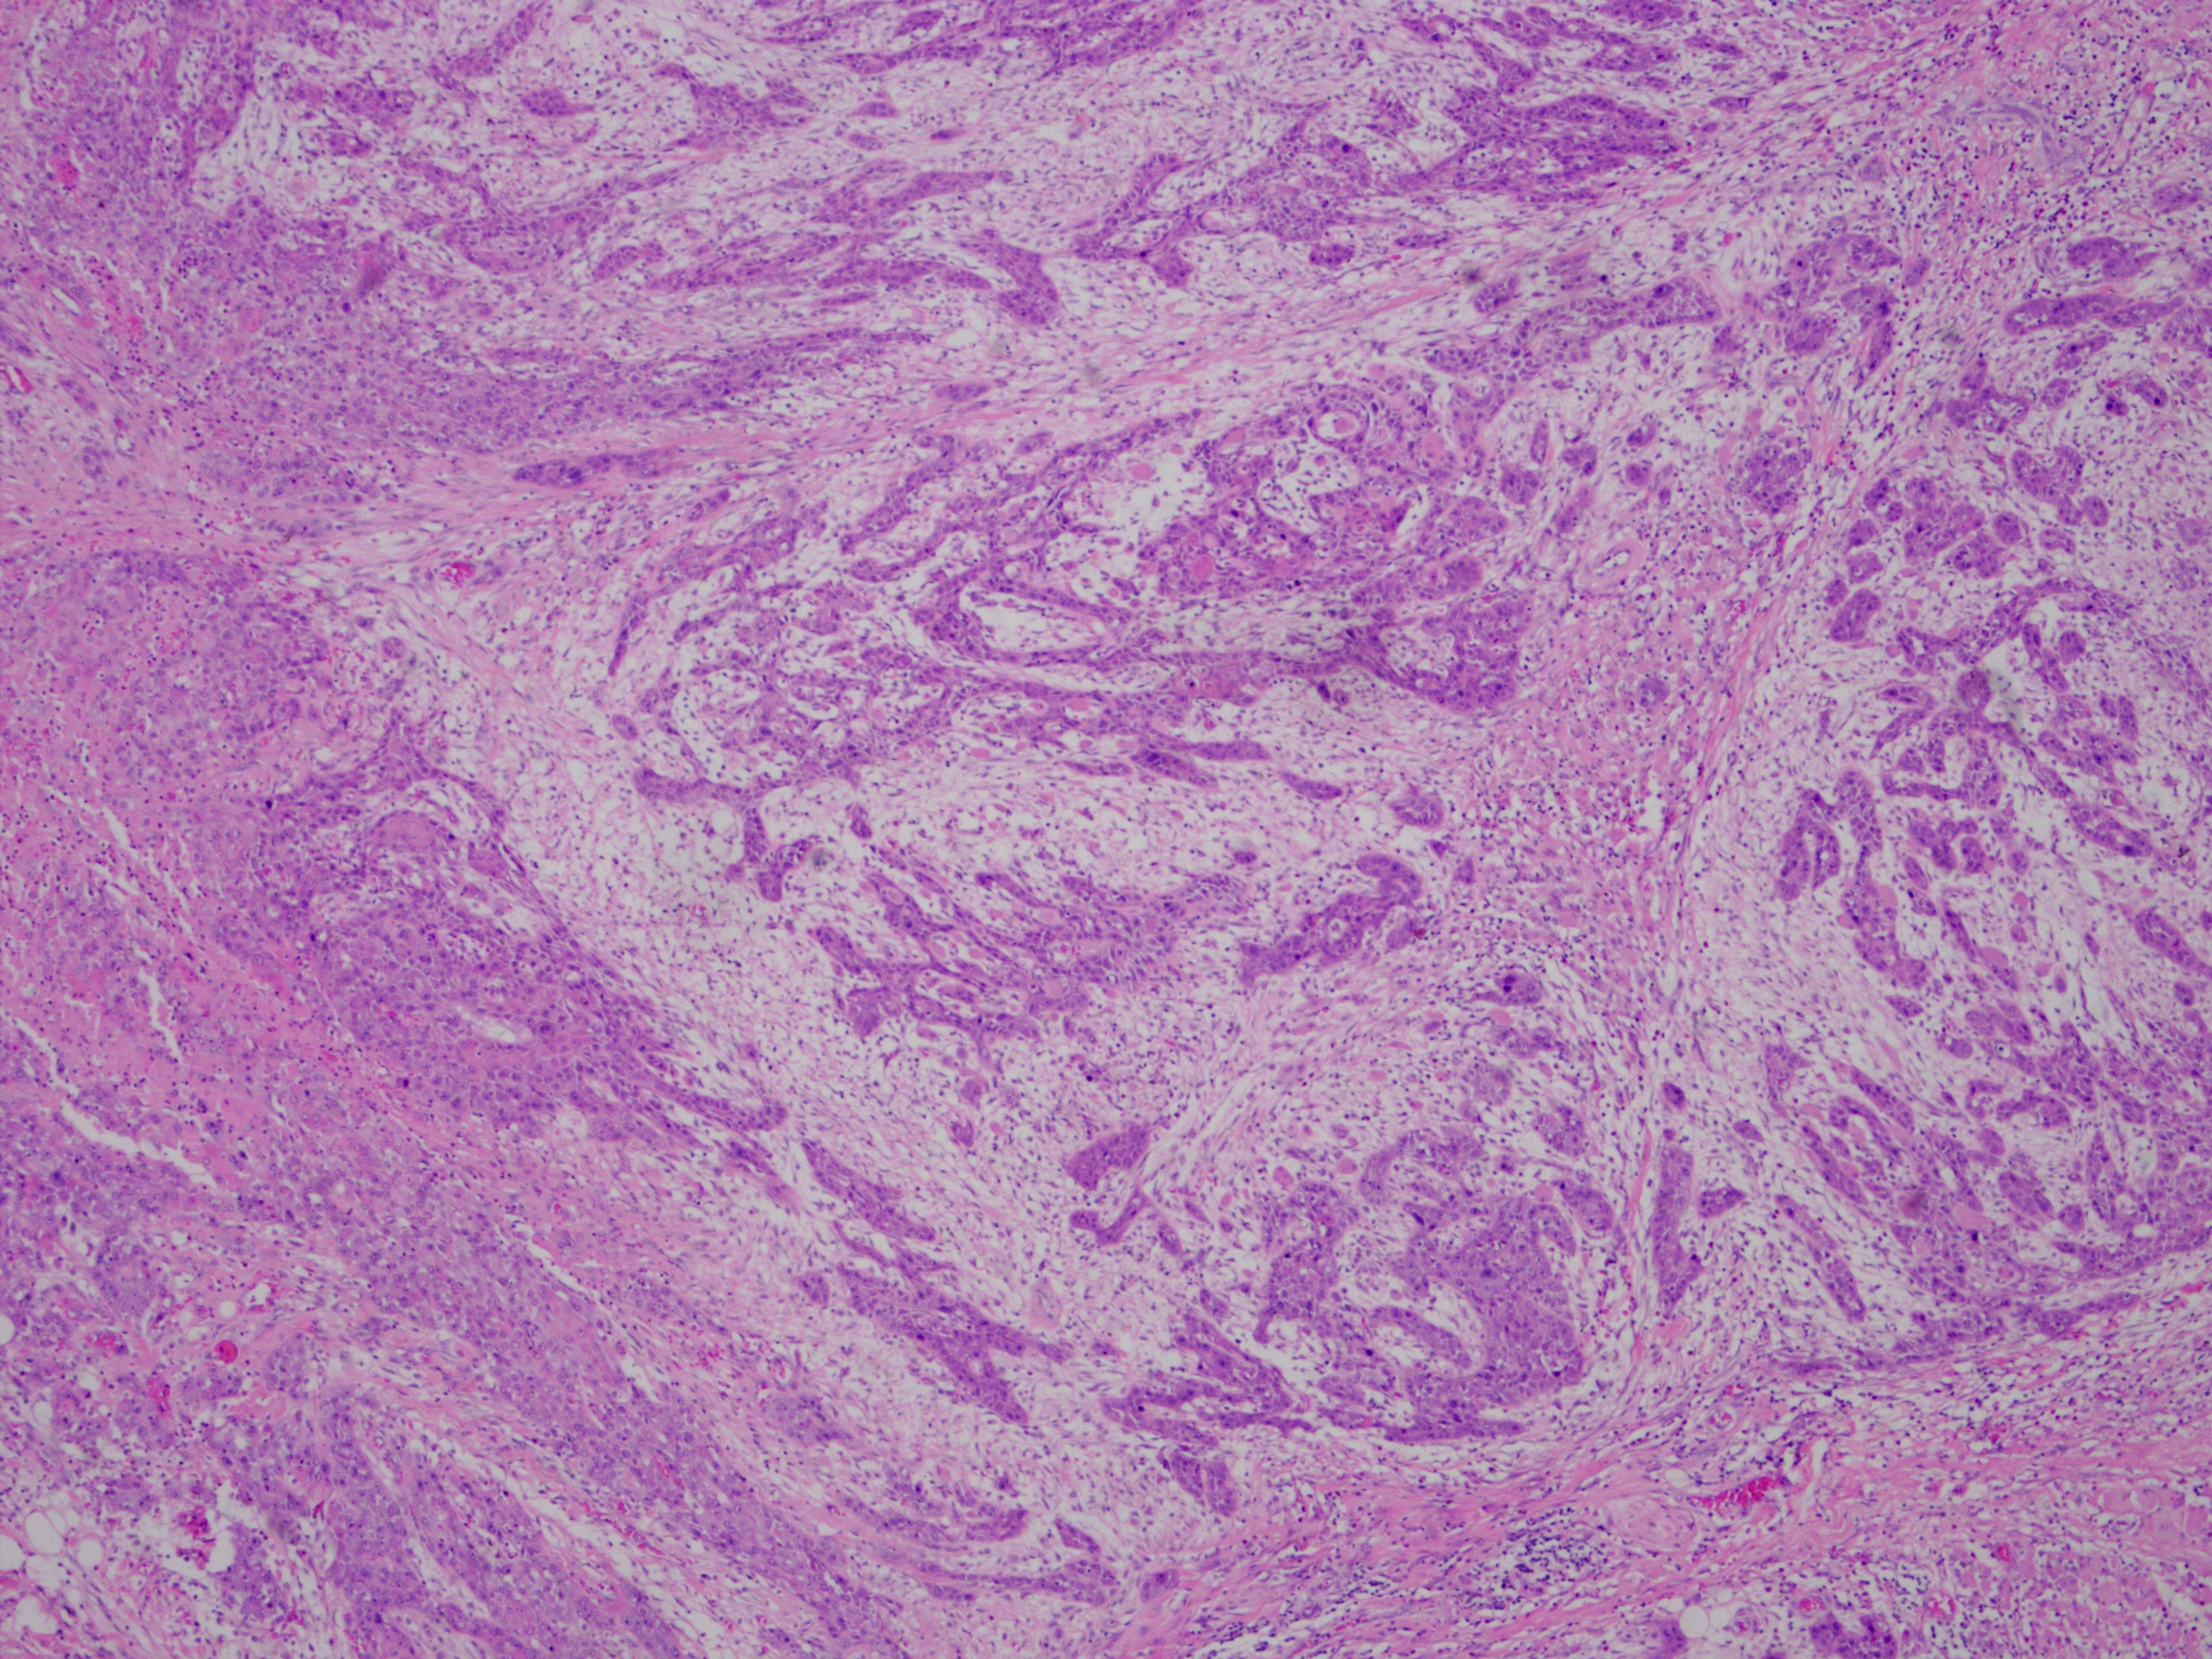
Image 1: H&E stain, original magnification x40.
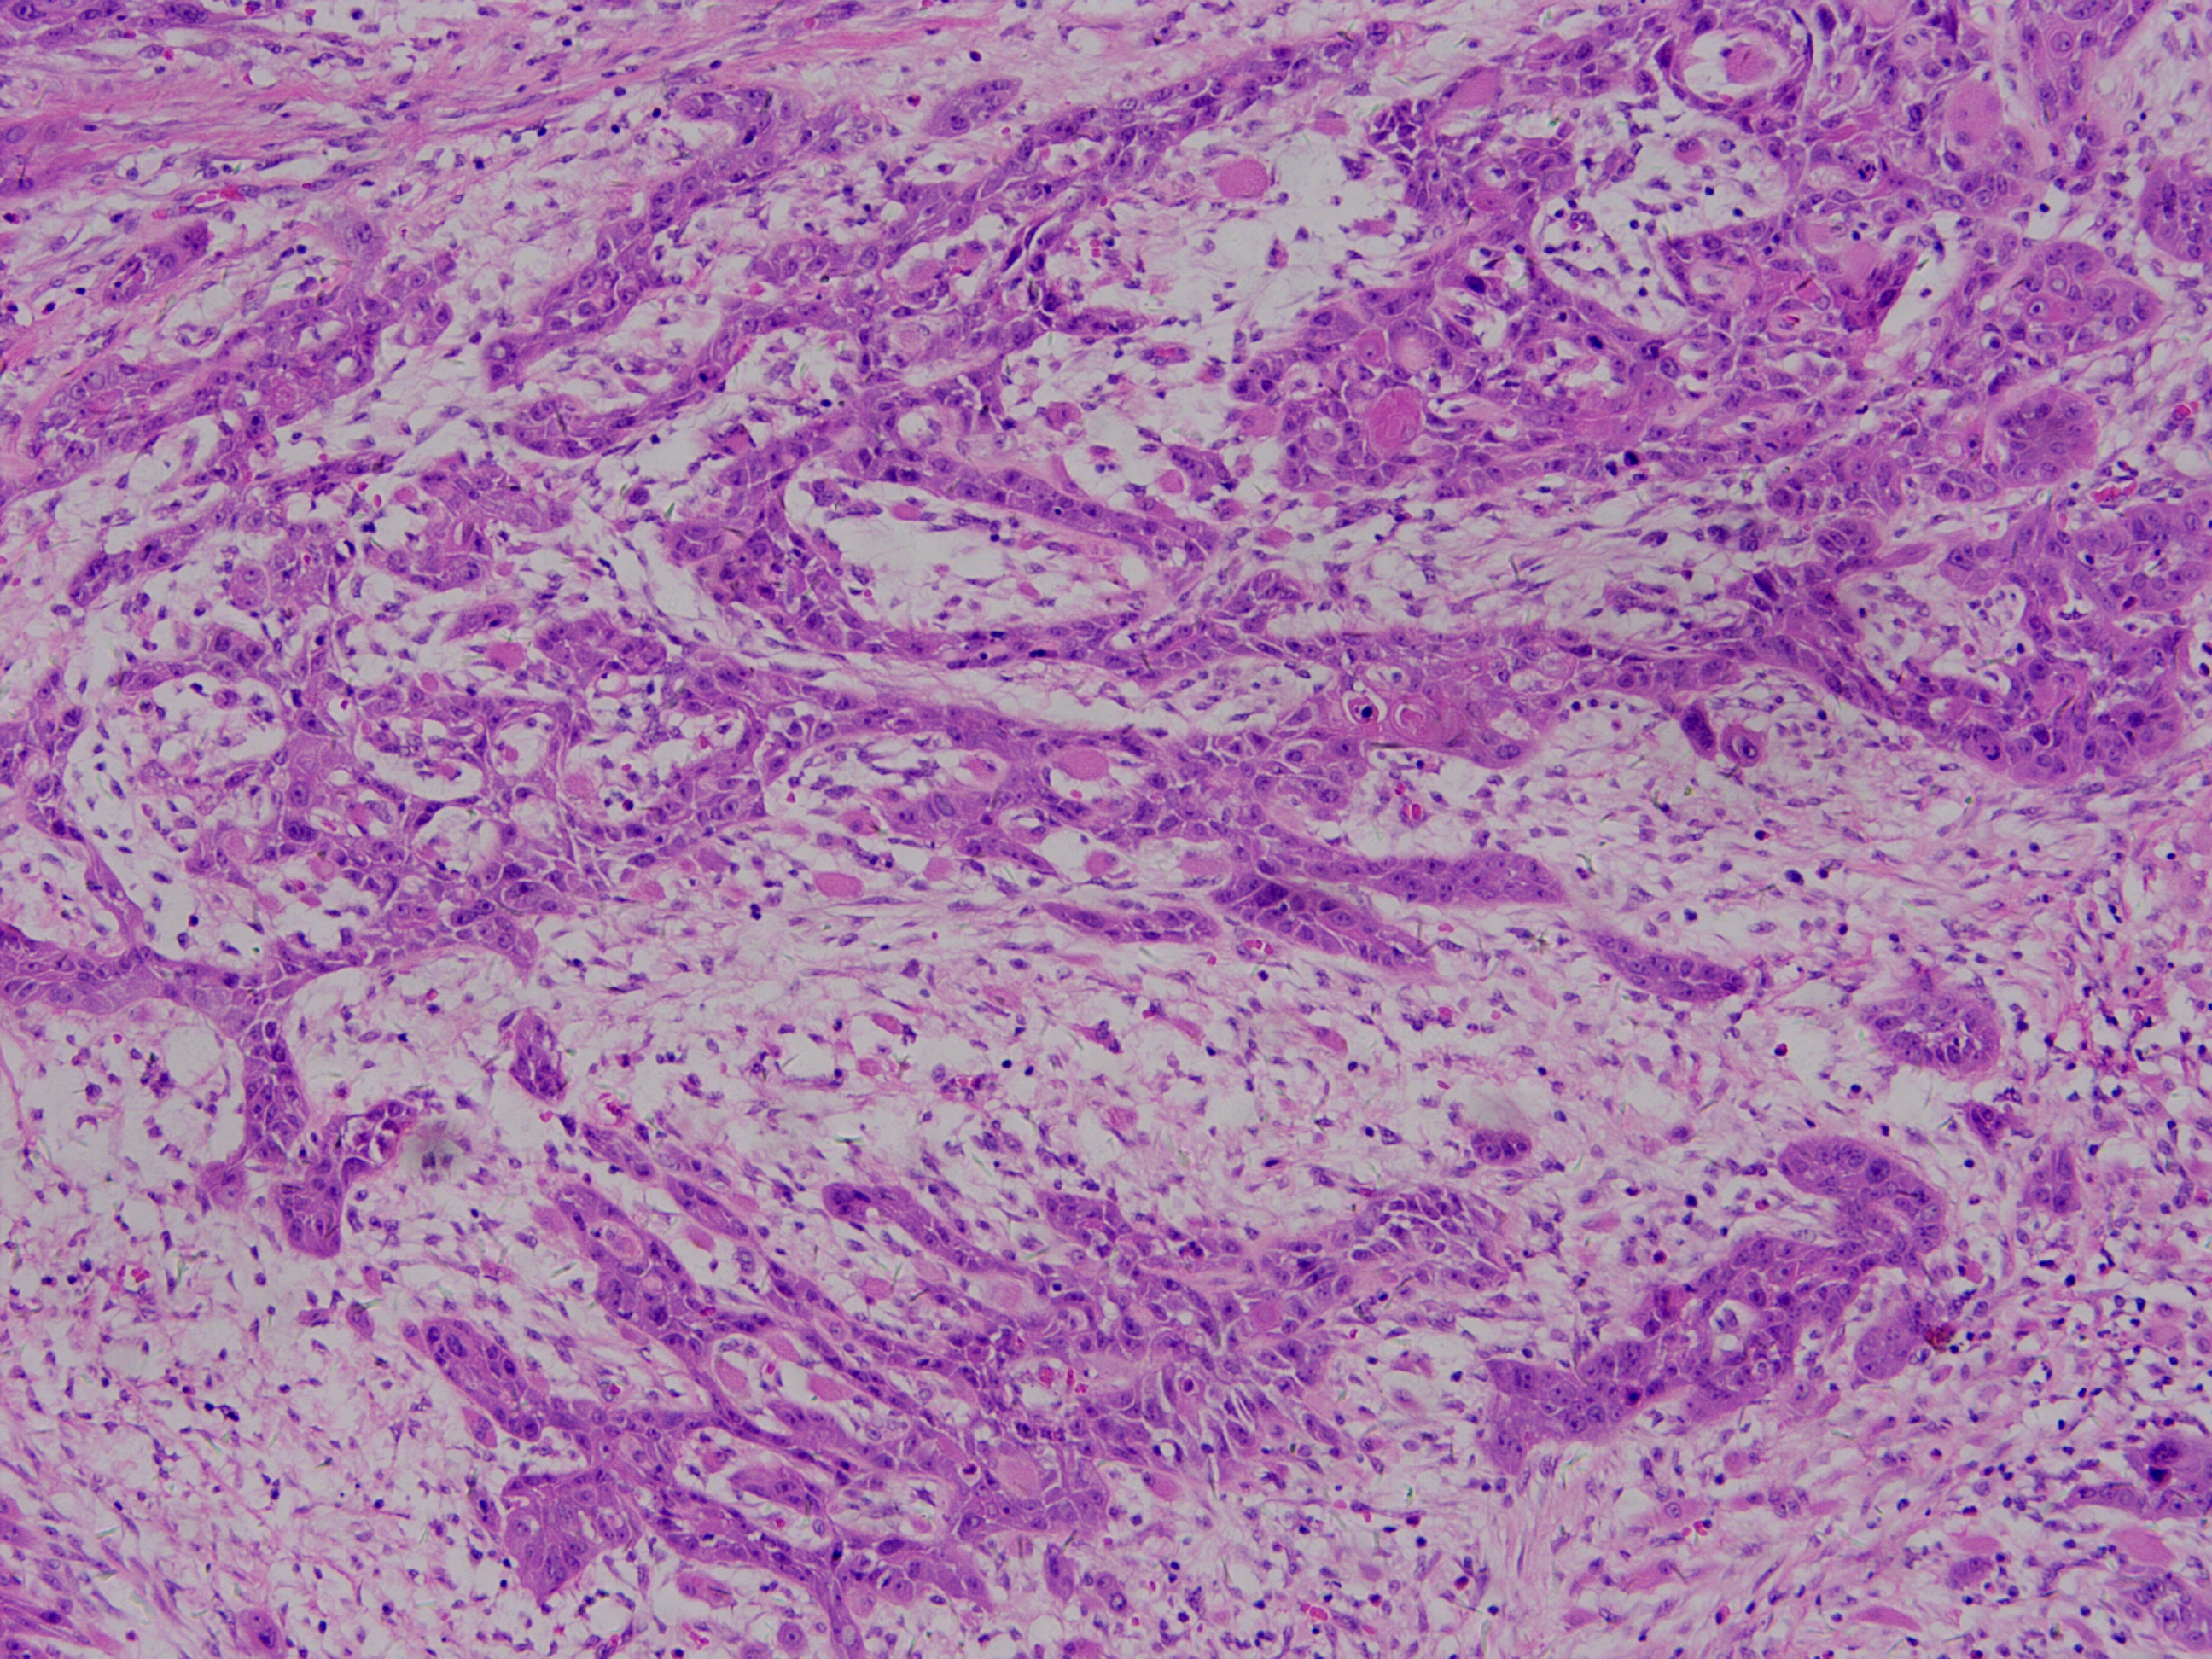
Image 2: H&E stain, original magnification x100.
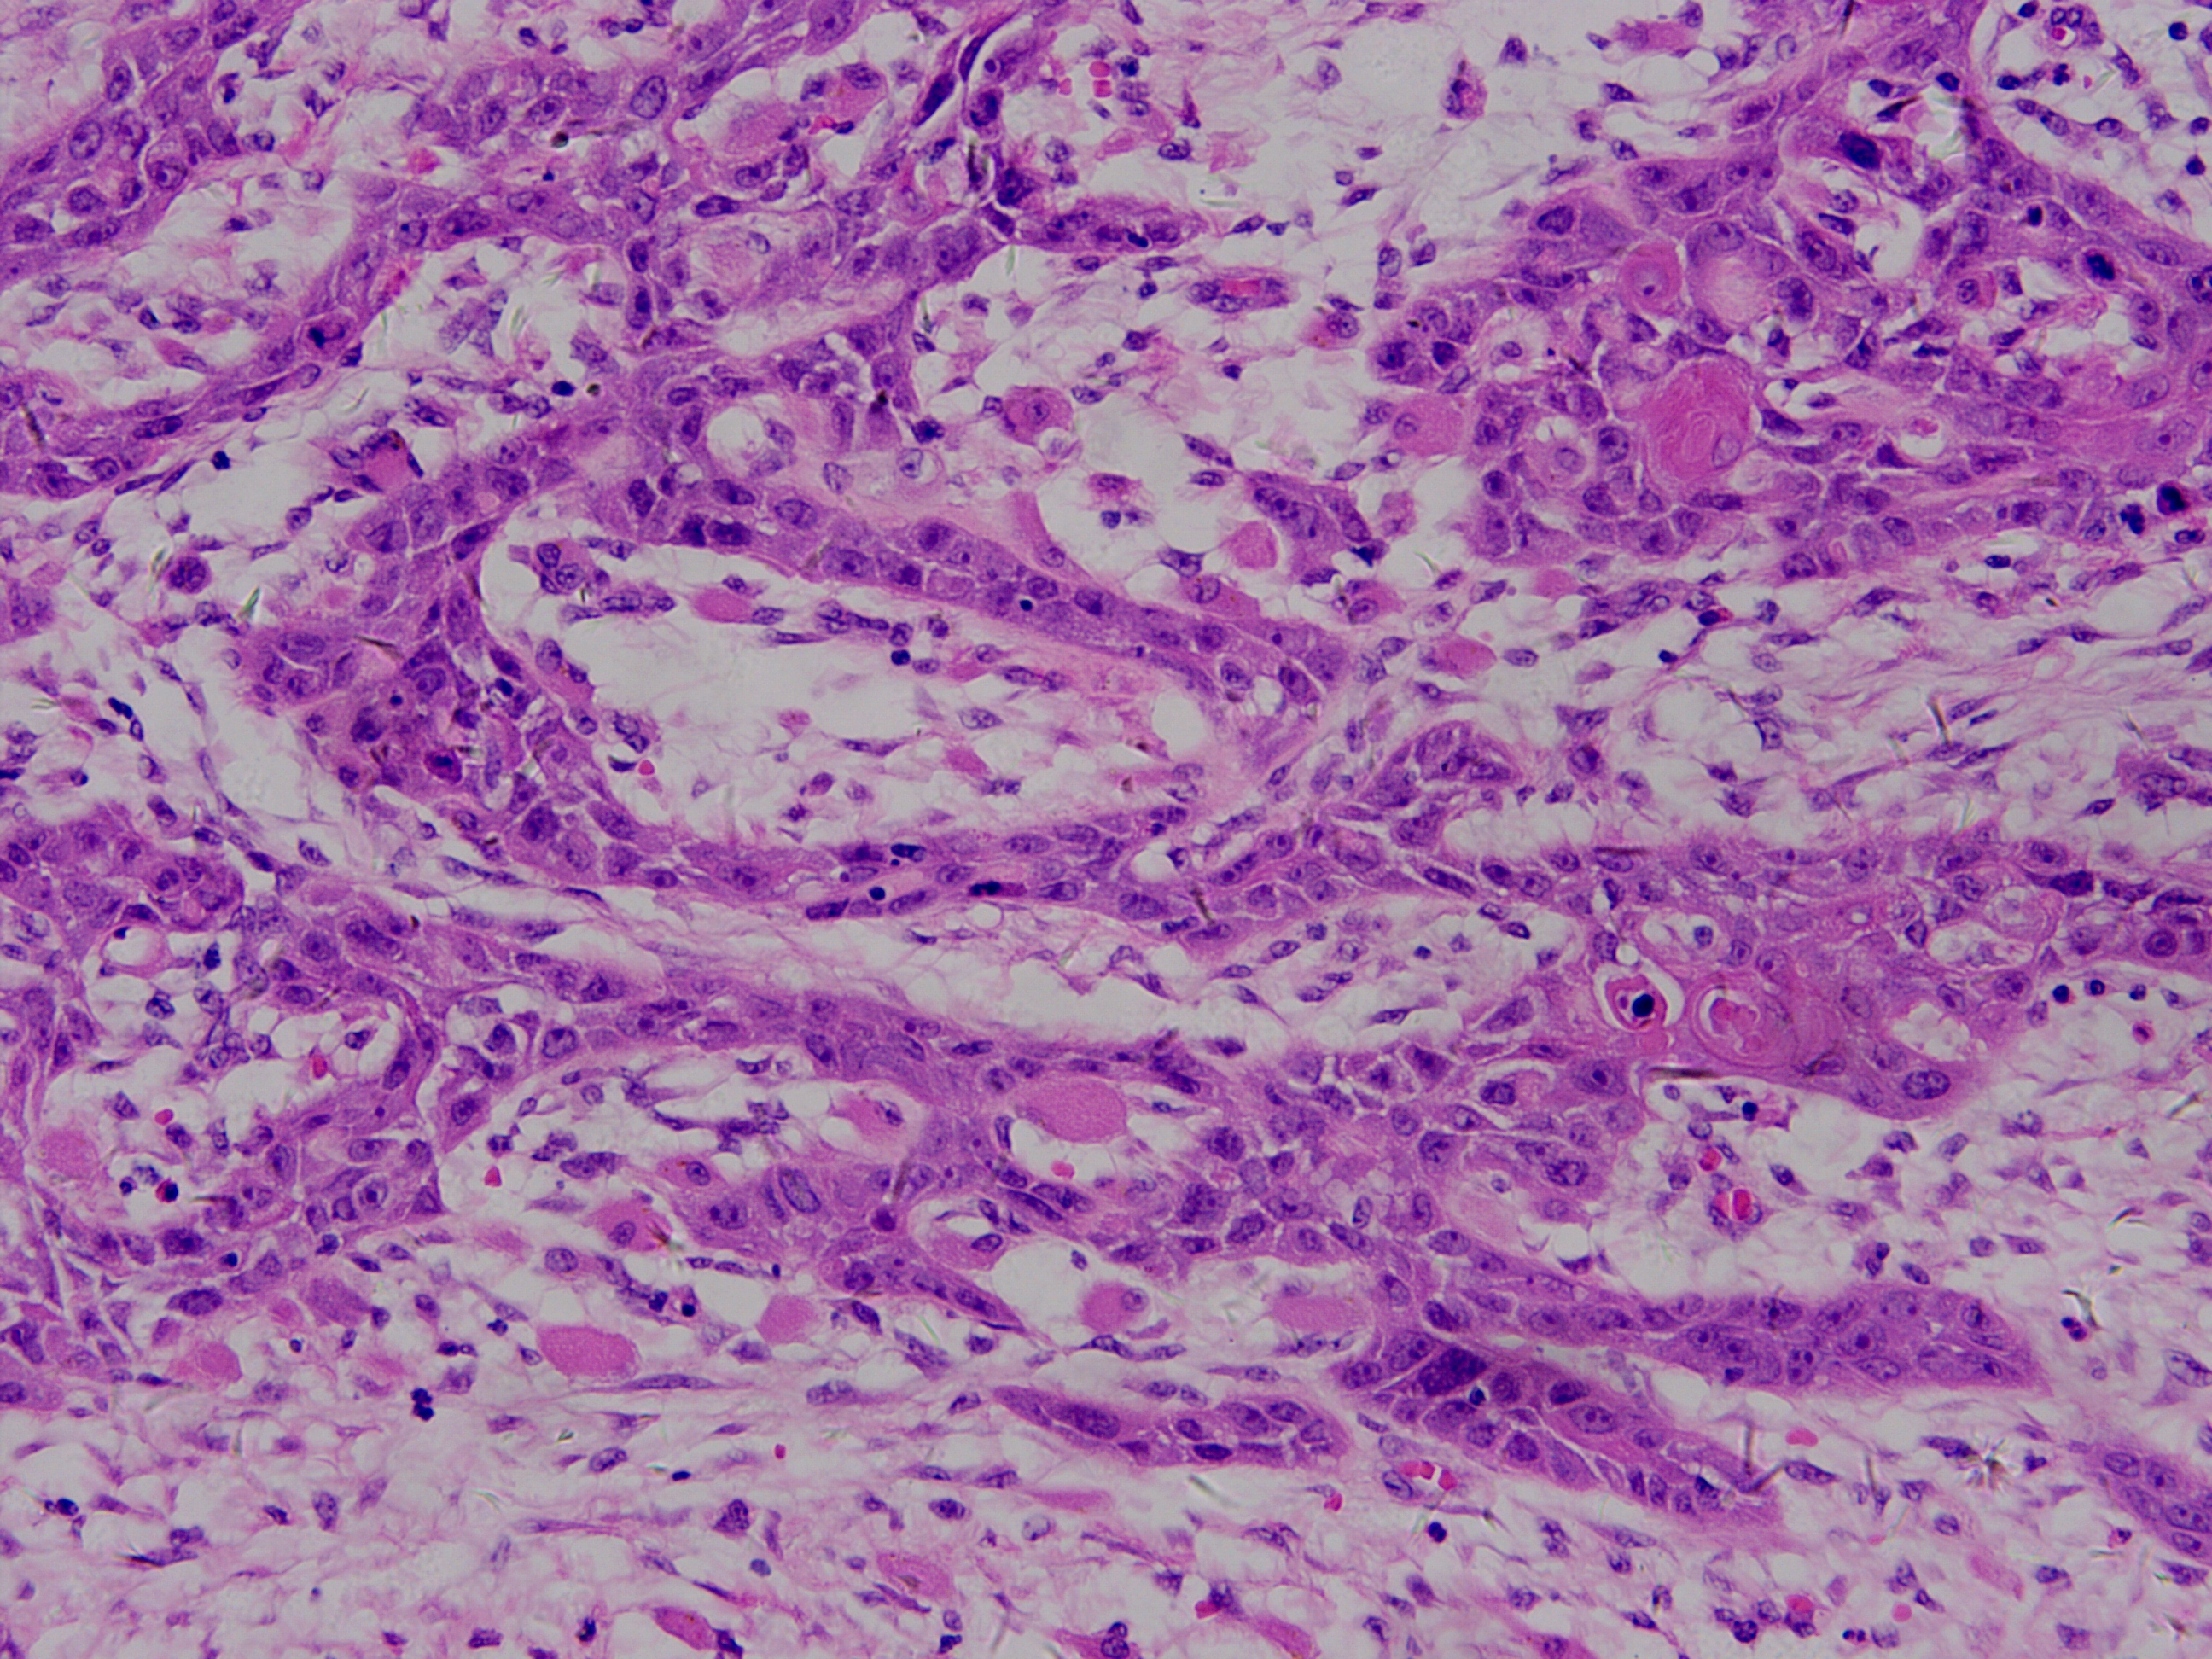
Image 3: H&E stain, original magnification x200.
Light microscopy, hematoxylin and eosin stain, tissue from the buccal mucosa. In view is the core of the tumor.
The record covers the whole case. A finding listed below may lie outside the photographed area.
The diagnosis is poorly differentiated squamous cell carcinoma (G3). The record notes perineural invasion and regional lymph node metastasis. No evidence of vascular invasion is recorded. The resection margin was negative.